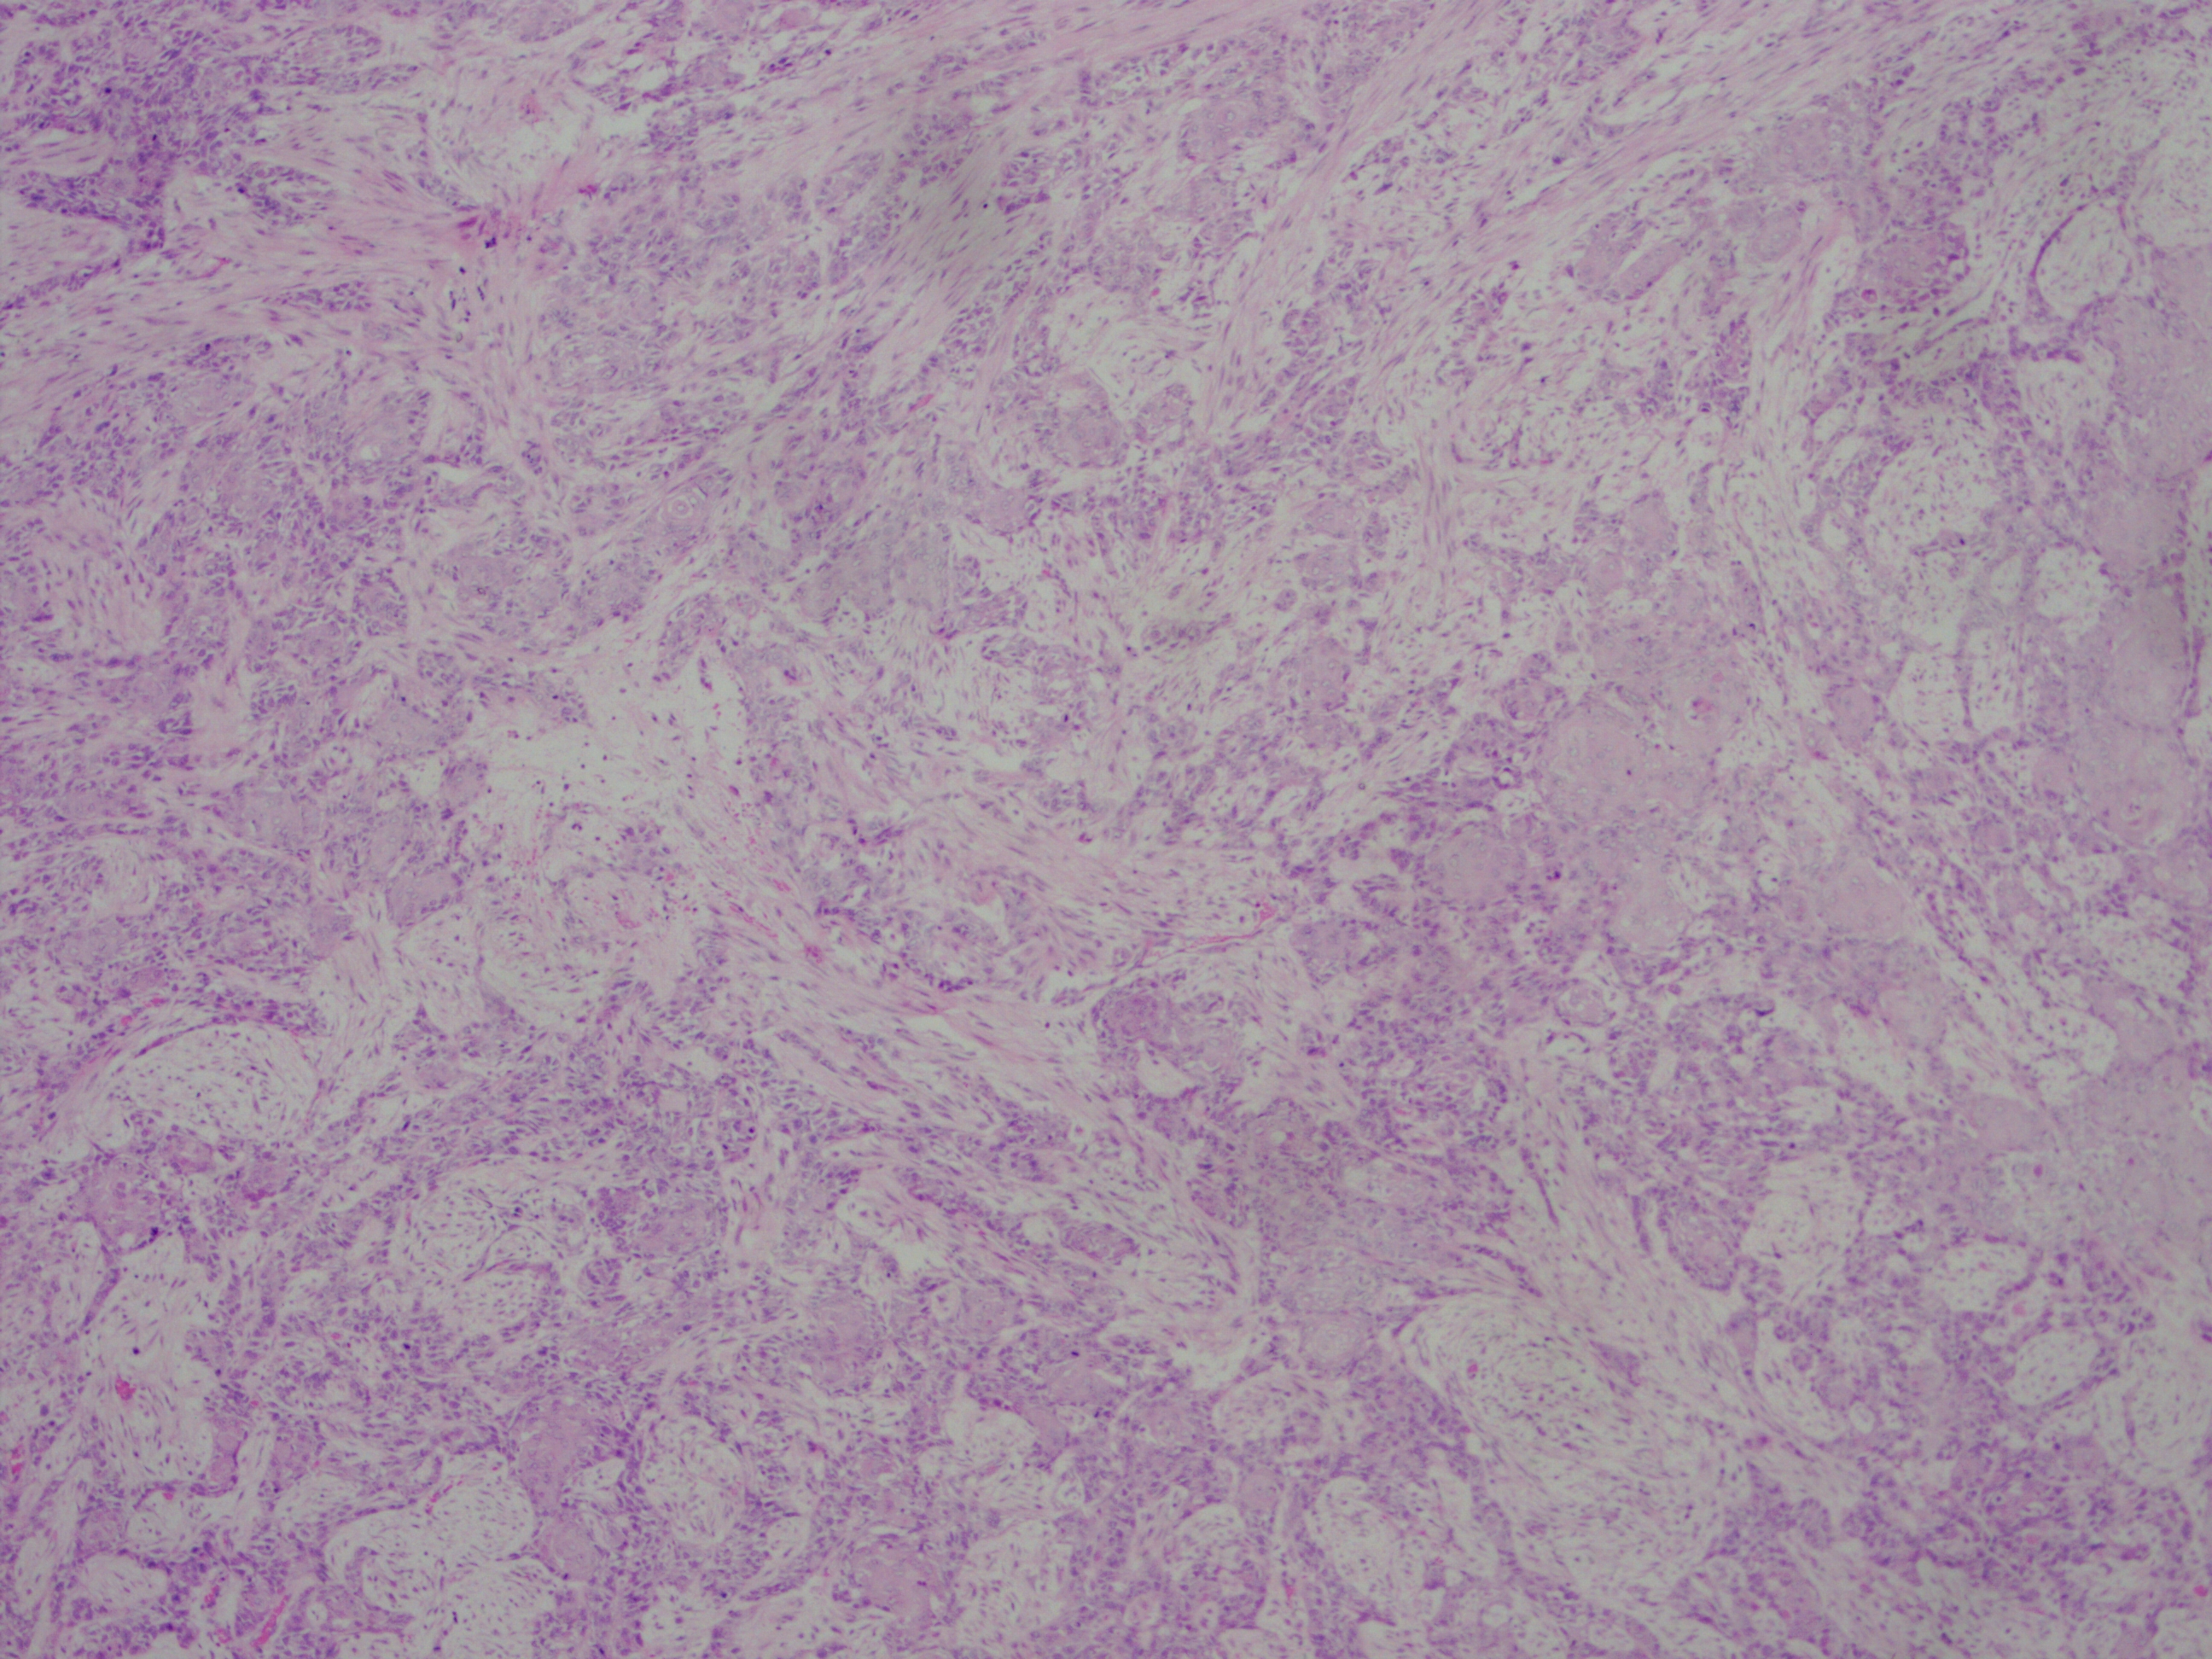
(H&E, 4x objective)
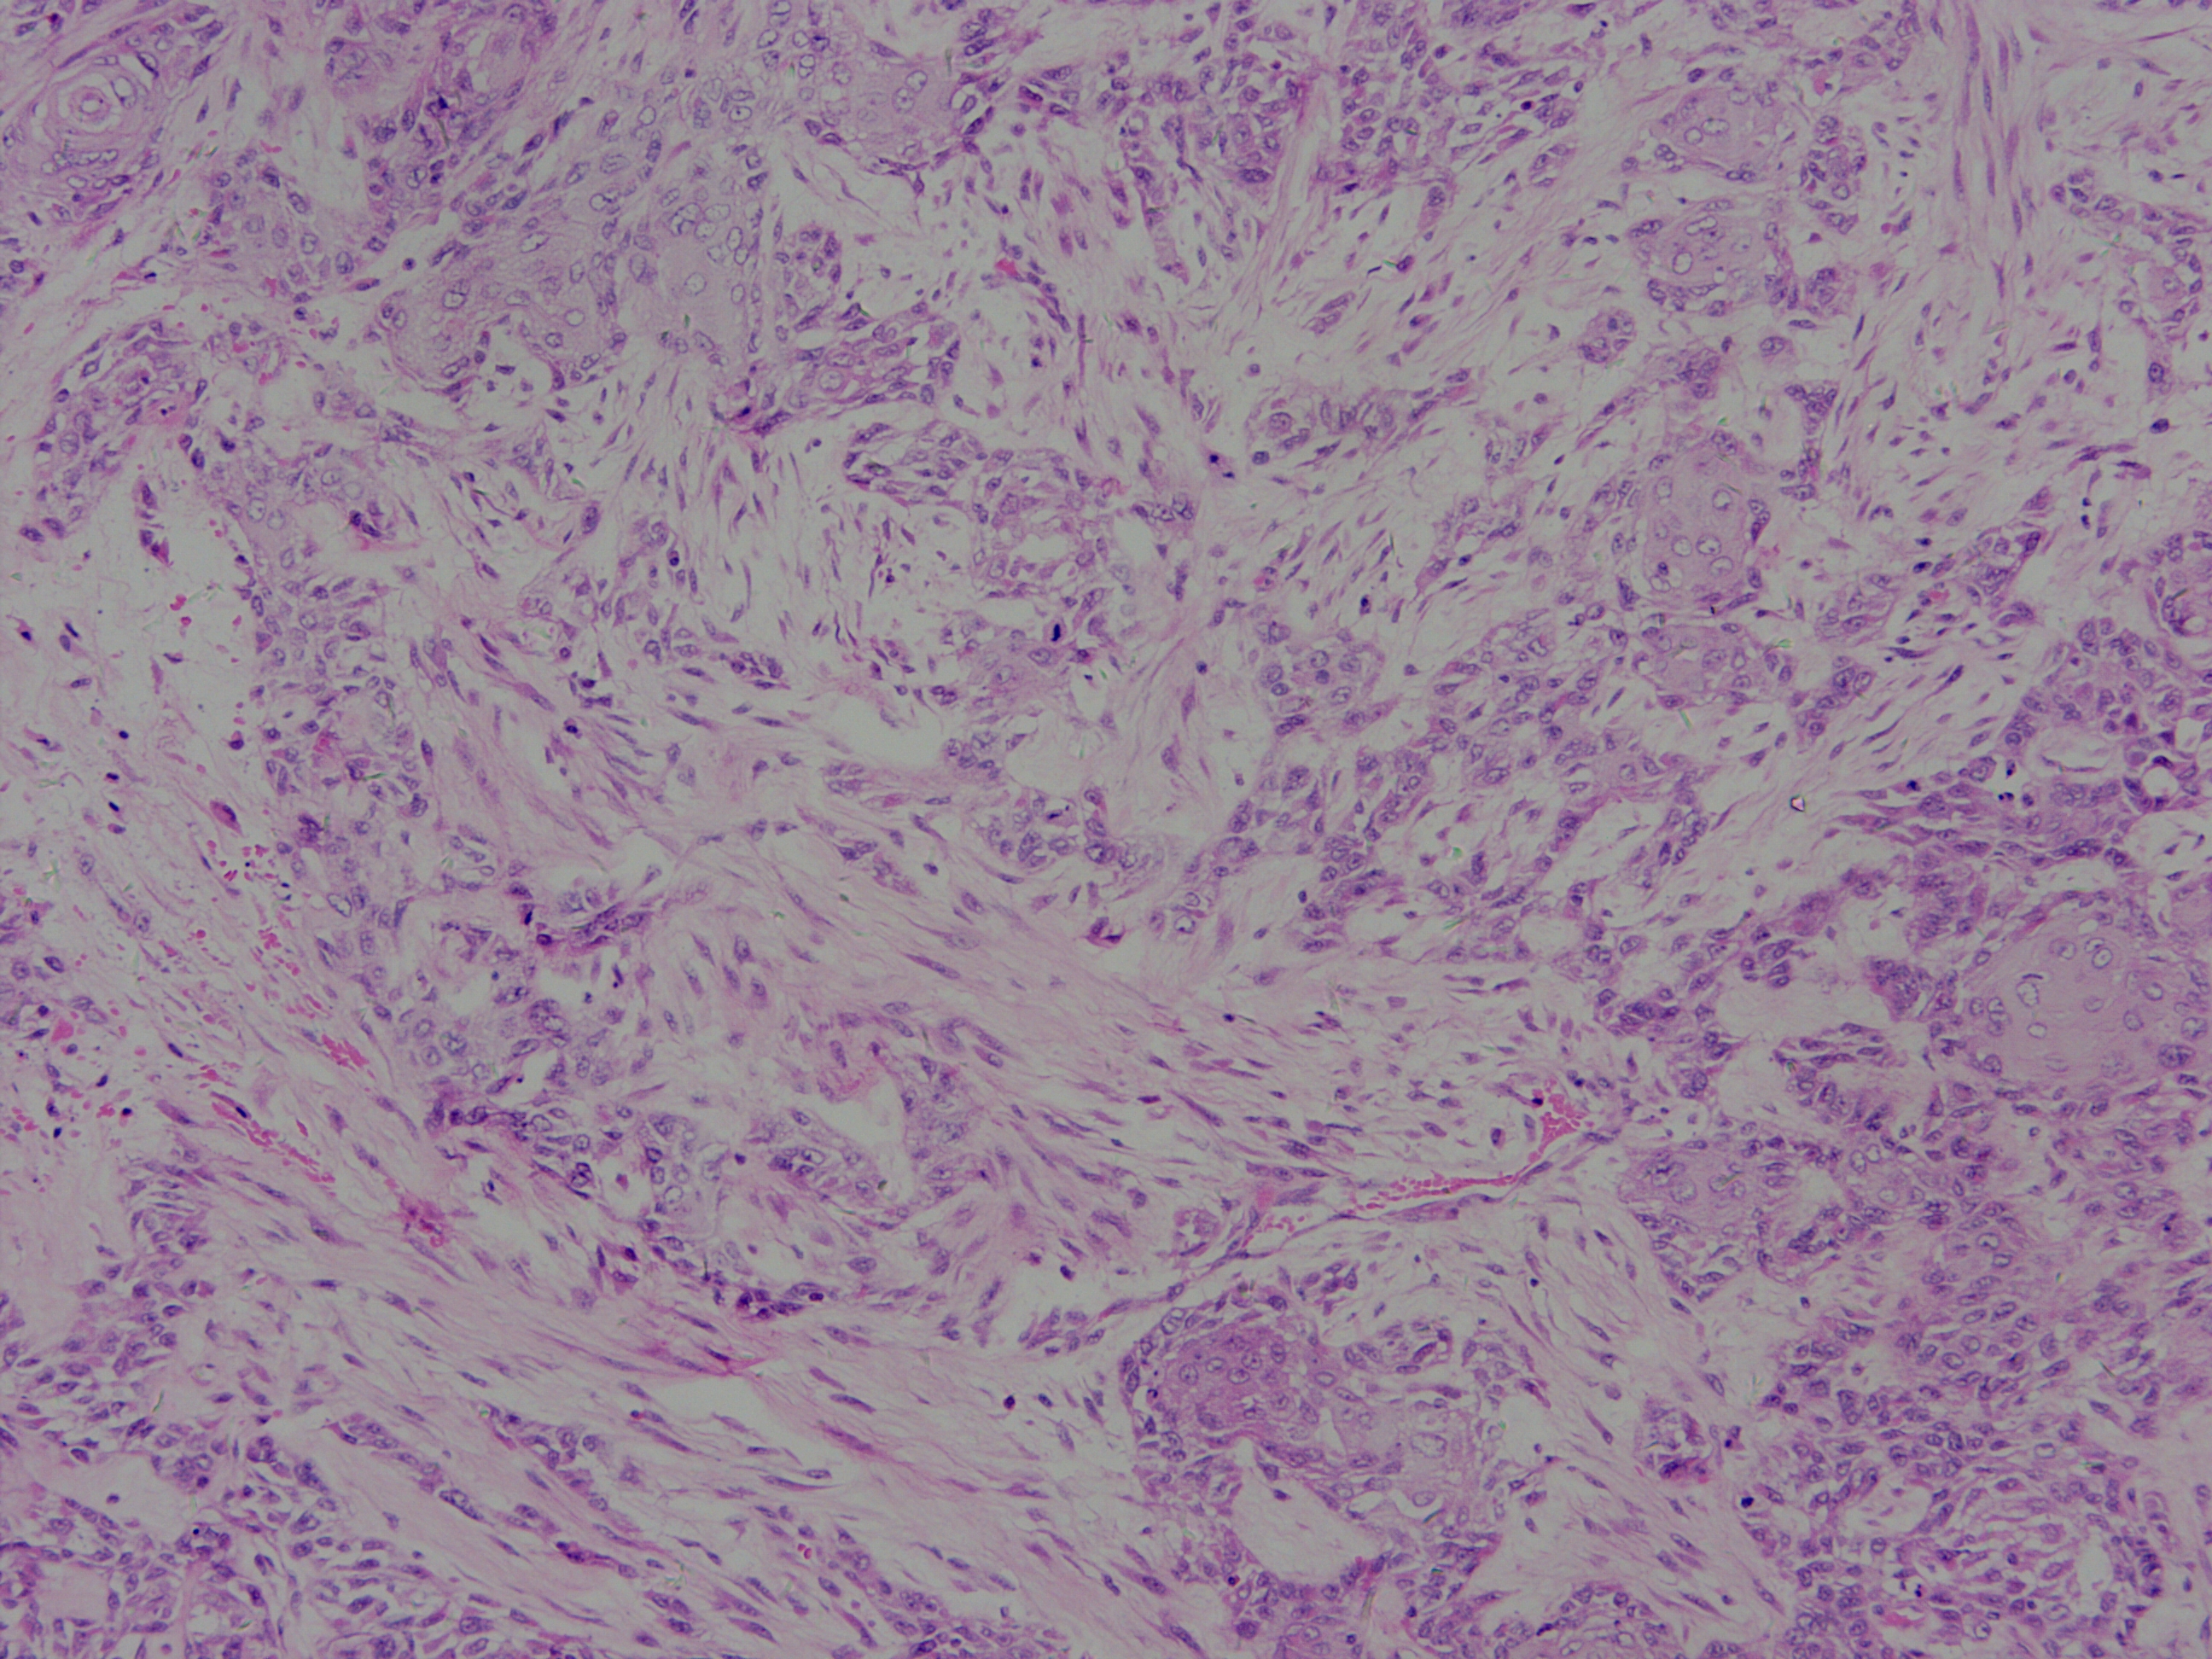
(H&E, 10x objective)
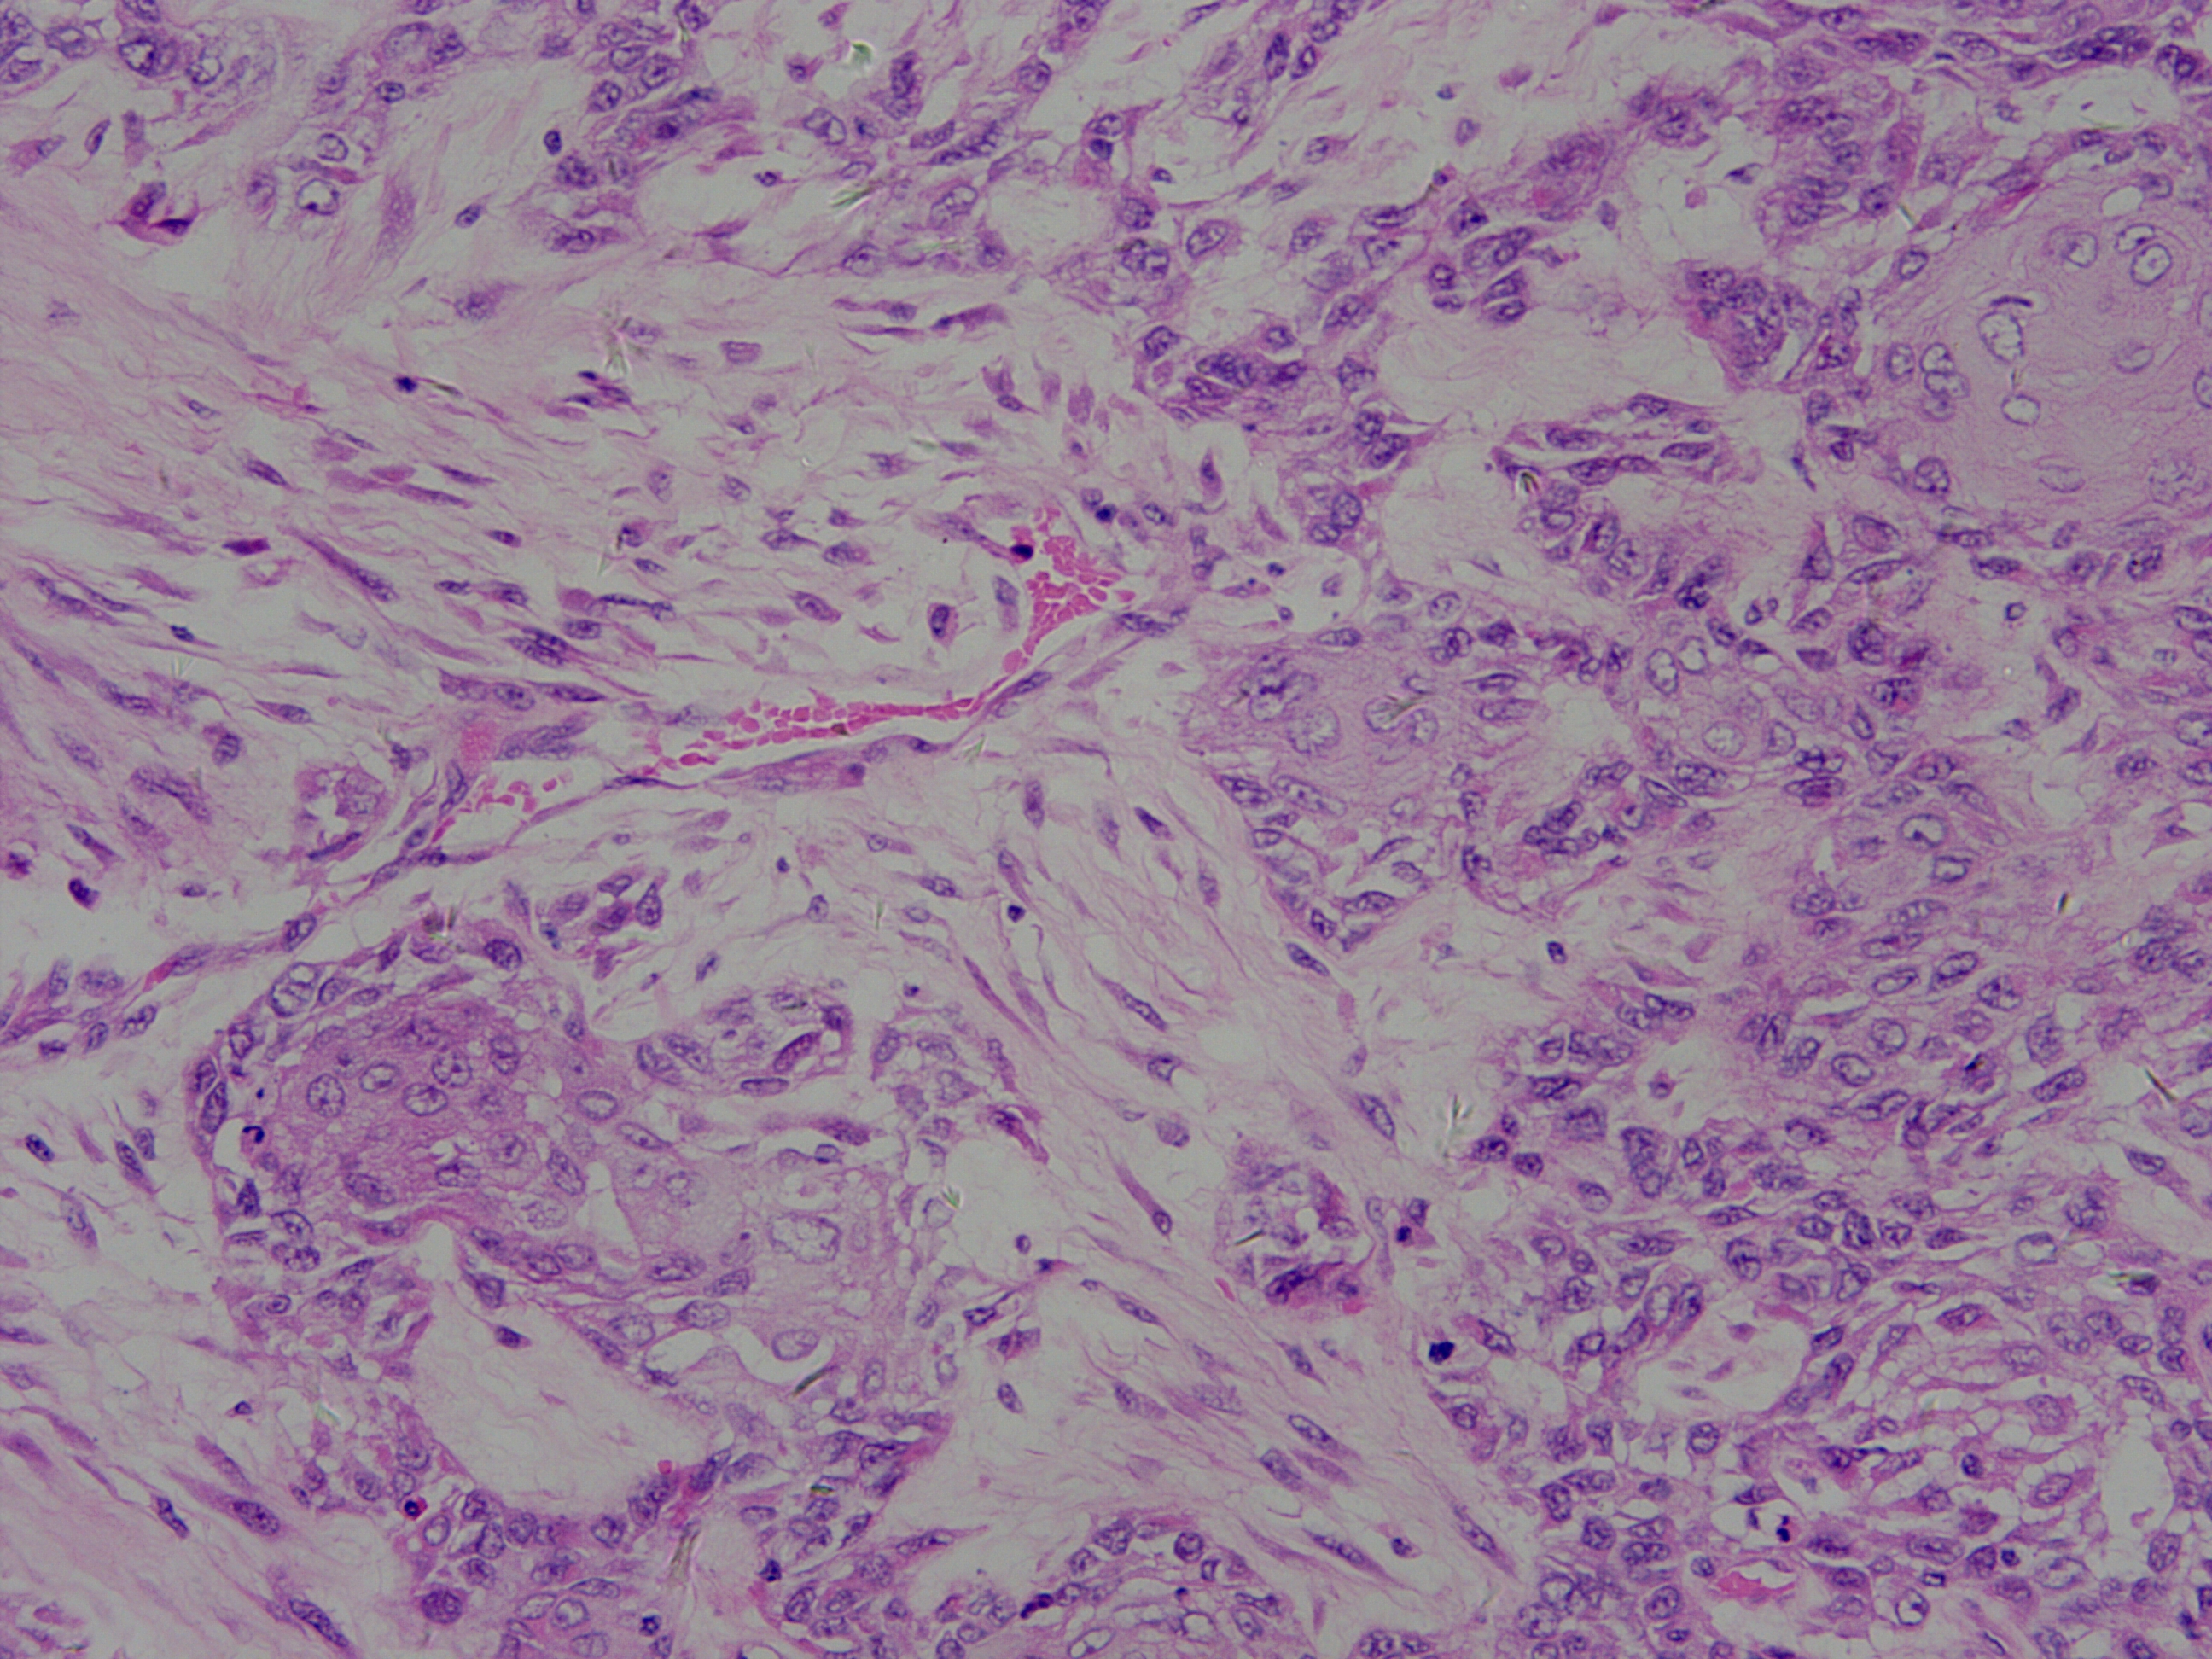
(H&E, 20x objective)
H&E section from the gingiva or jaw showing the tumor core.
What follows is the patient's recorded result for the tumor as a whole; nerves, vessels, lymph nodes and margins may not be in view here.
Diagnosis: oral squamous cell carcinoma
Differentiation: poorly differentiated
Vascular invasion: not noted
Perineural invasion: not noted
Regional lymph node metastasis: noted
Resection margin: clear of tumor